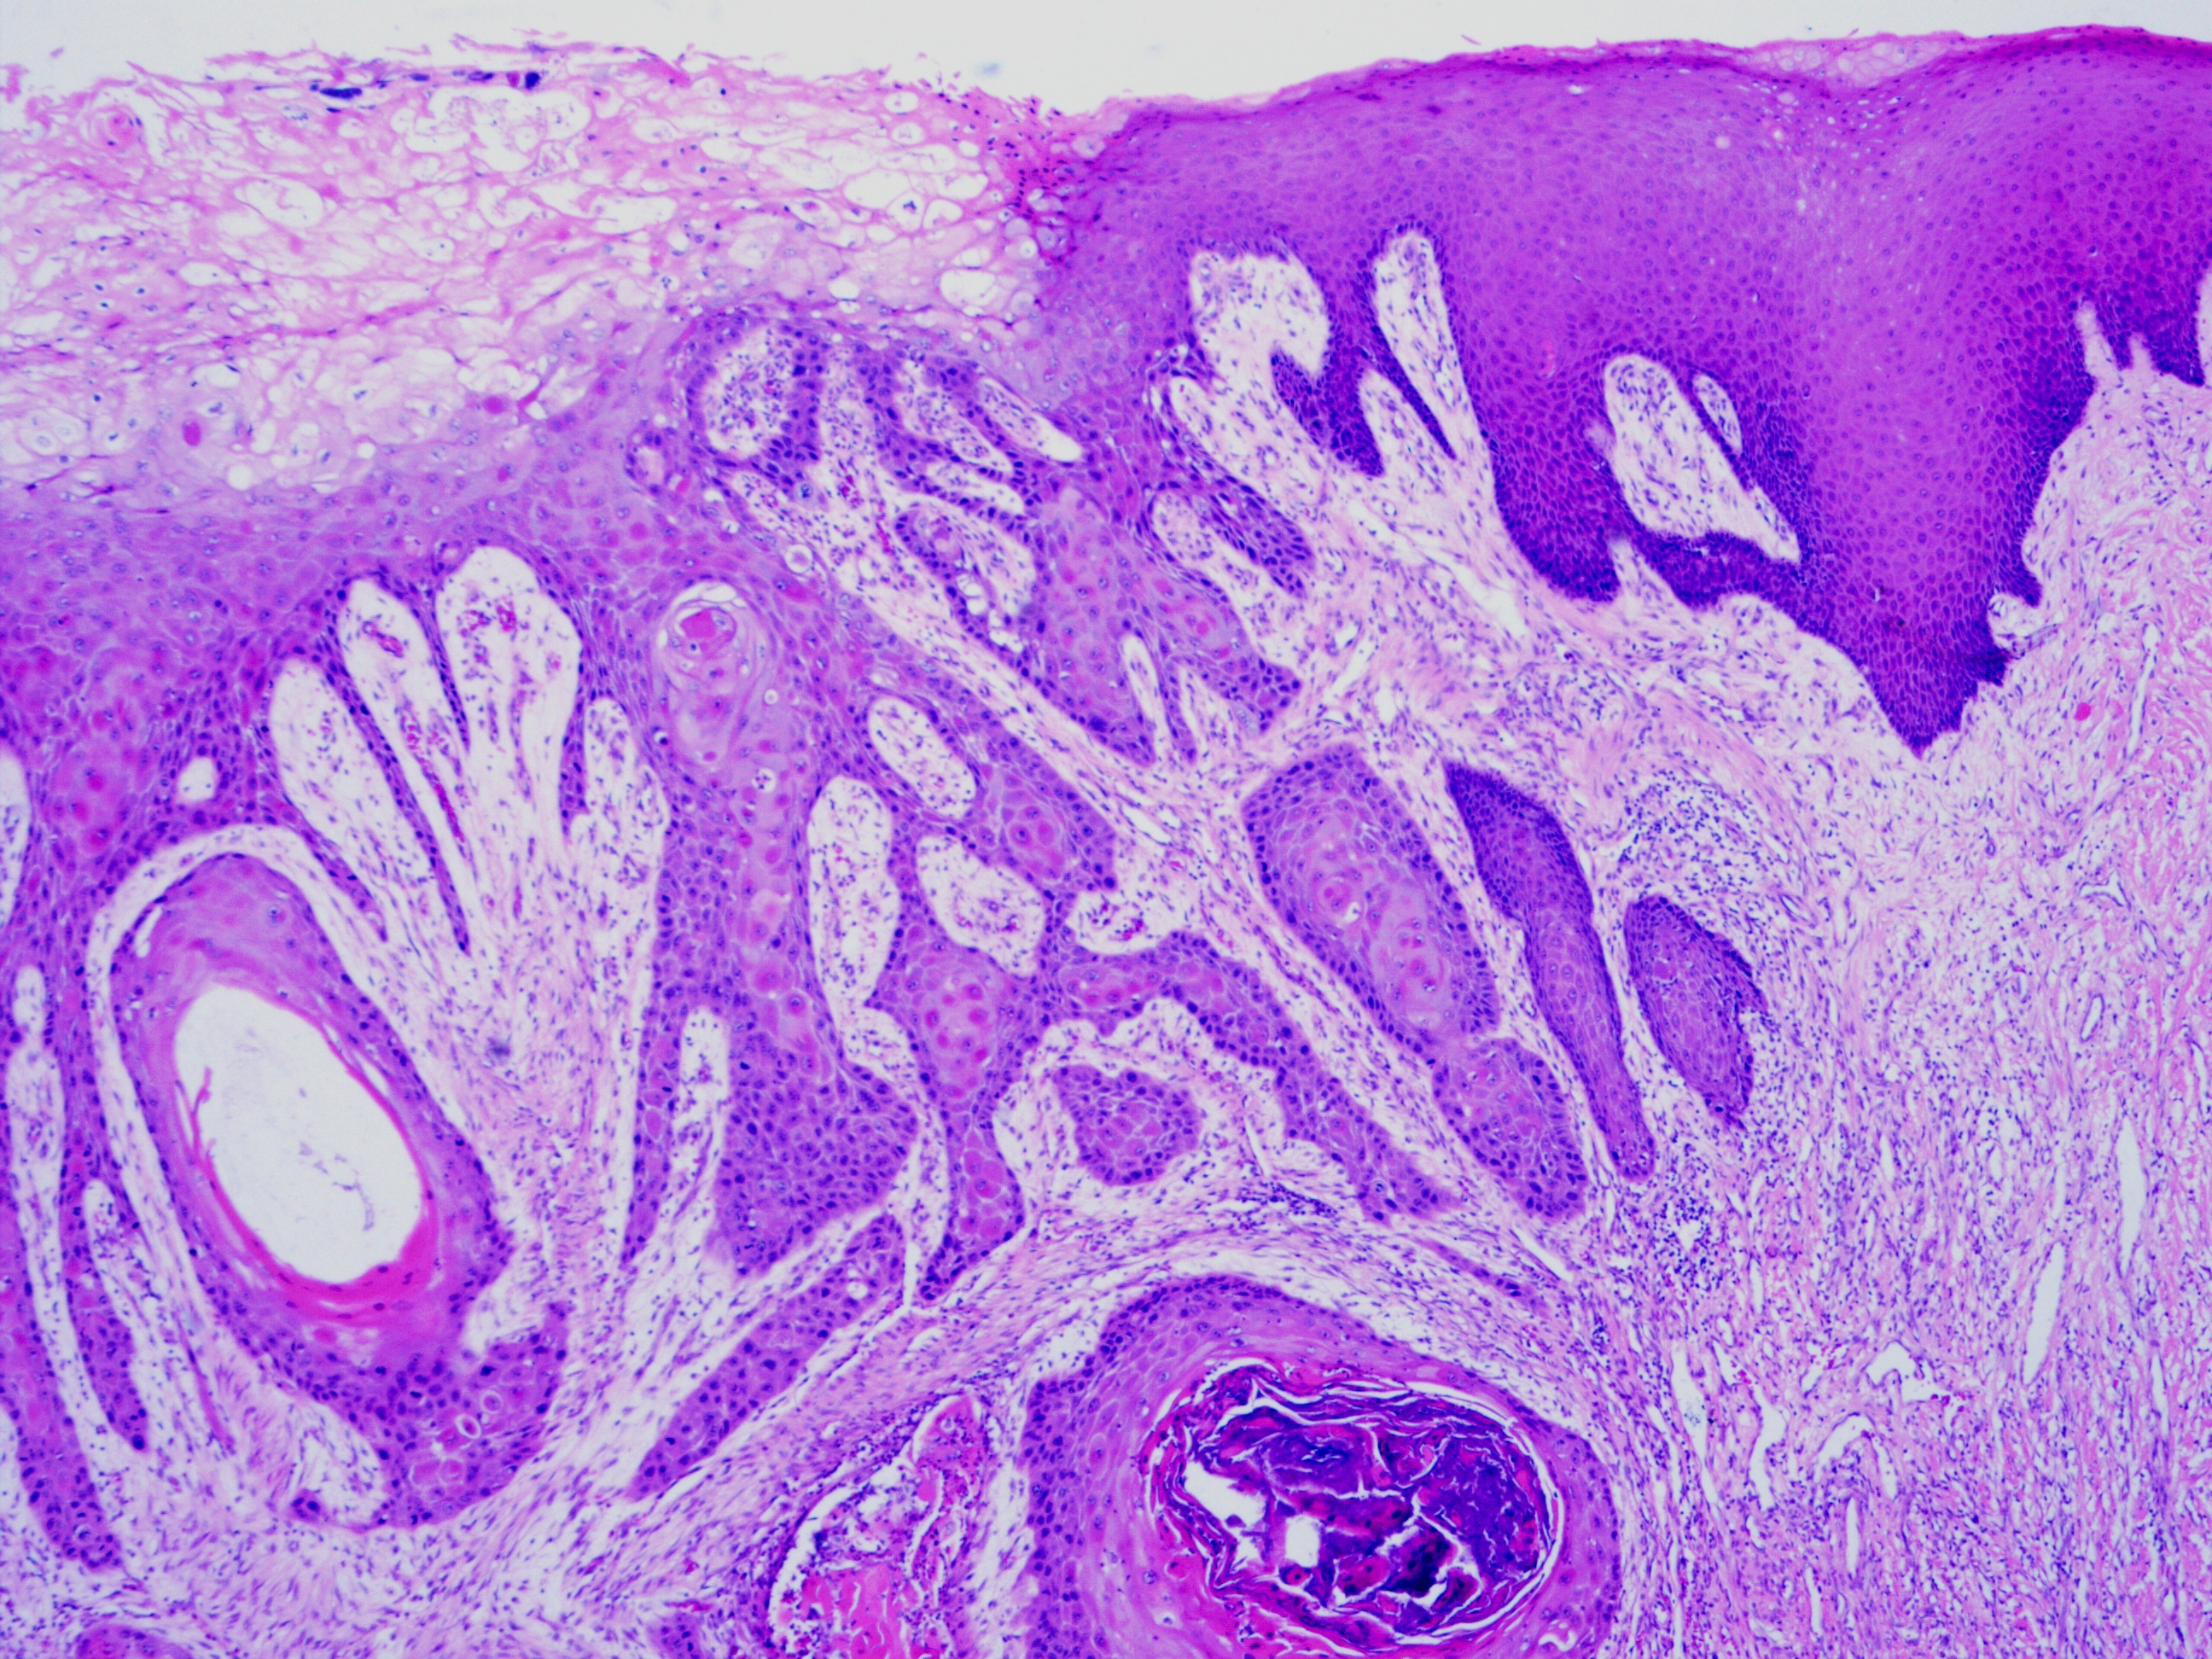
View 1: total magnification 40×.
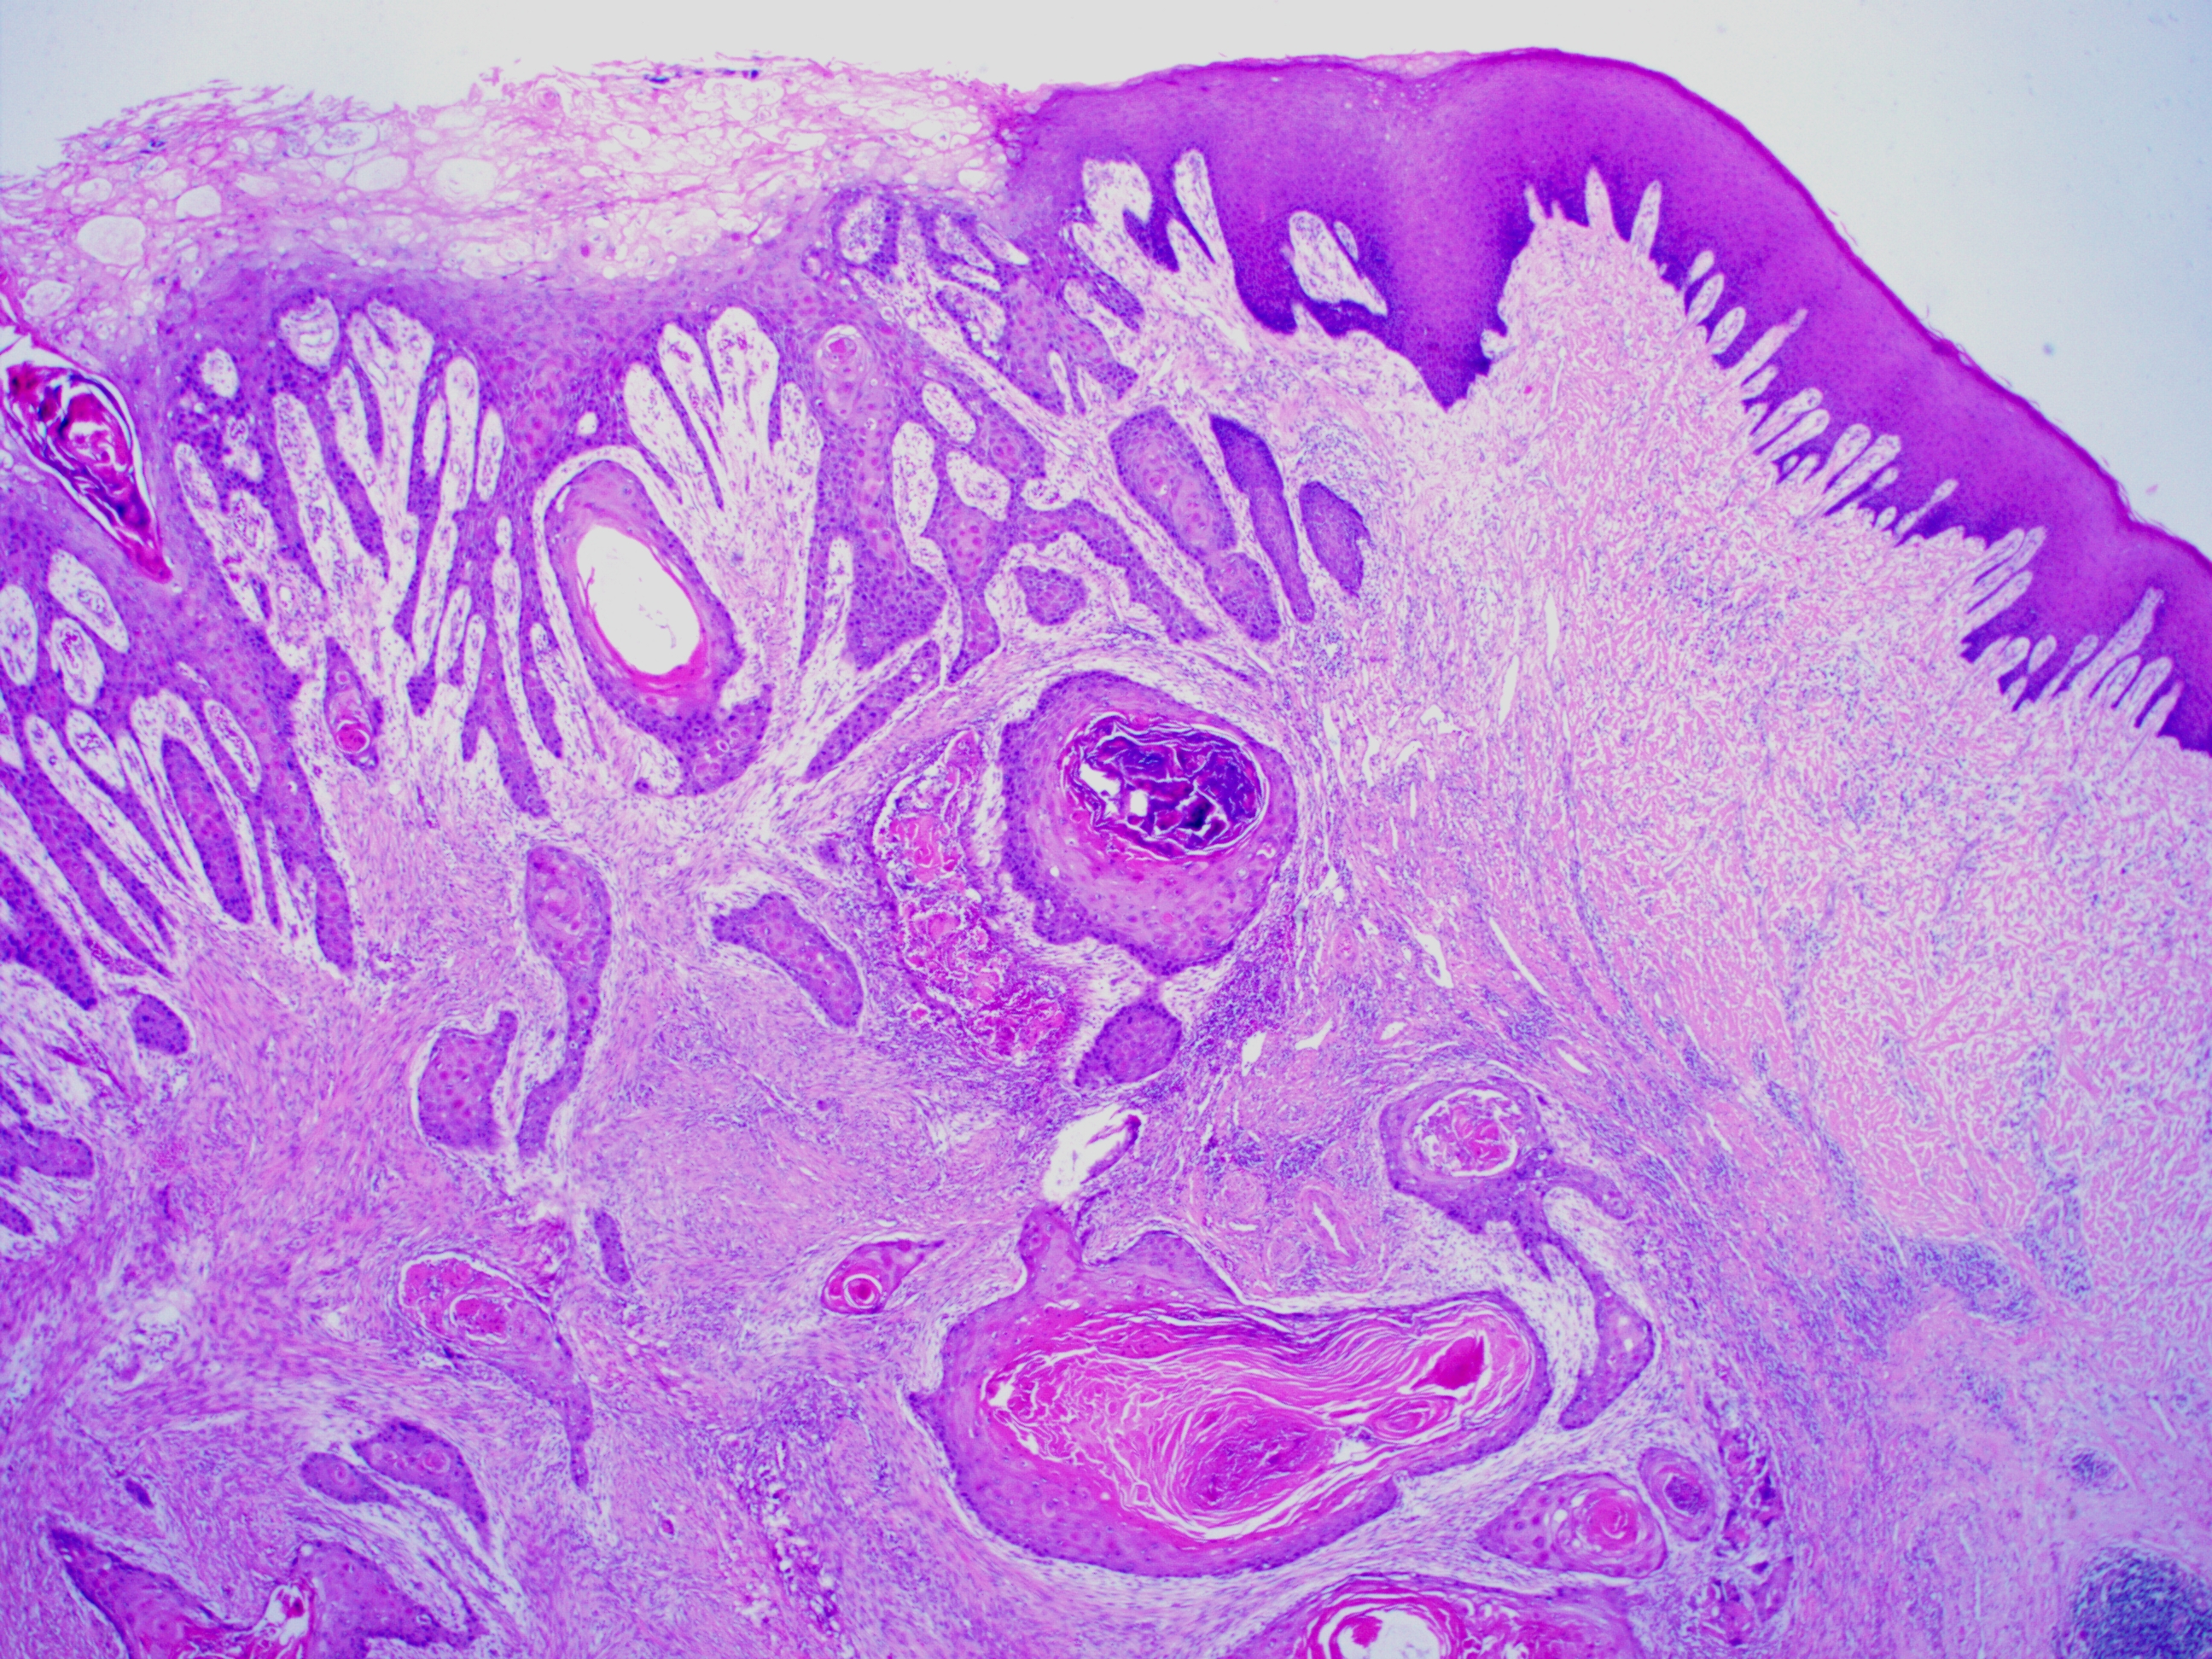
View 2: total magnification 20×.
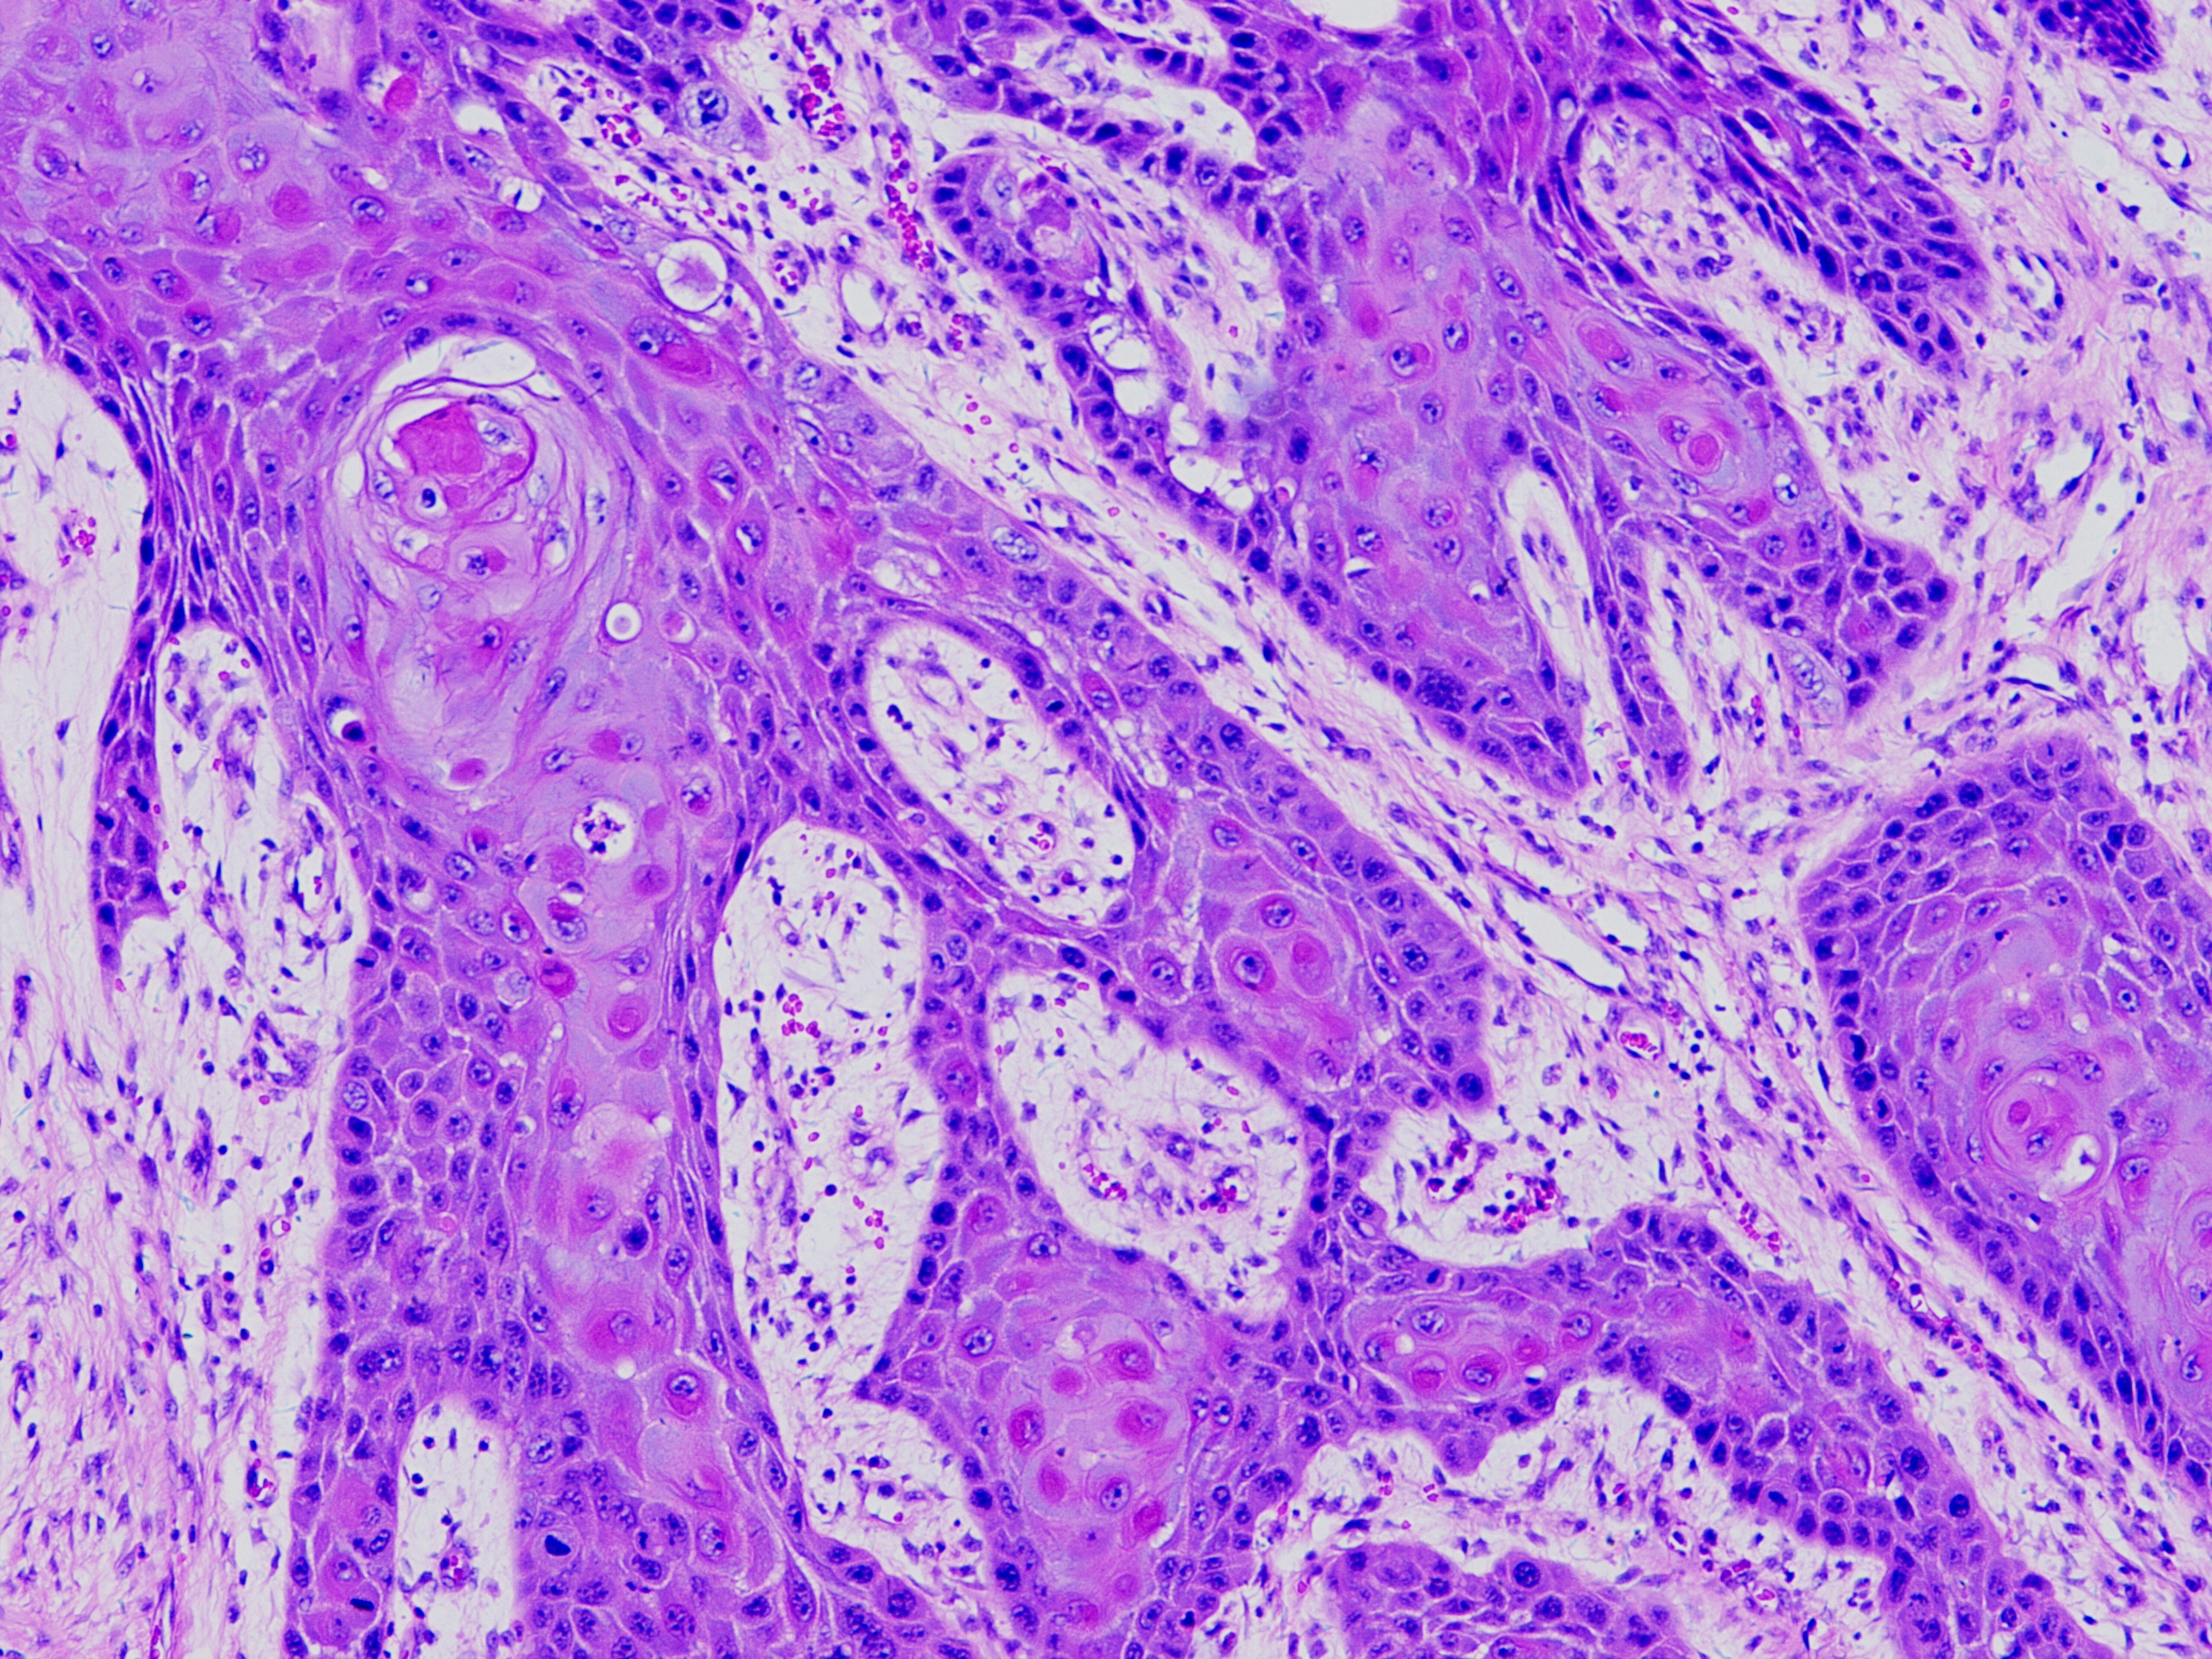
View 3: total magnification 100×.
Formalin-fixed, paraffin-embedded tissue from the gingiva or jaw, stained with H&E; three microscope photos from the lesion.
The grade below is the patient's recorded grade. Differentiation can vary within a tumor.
The diagnosis is squamous cell carcinoma, well differentiated.